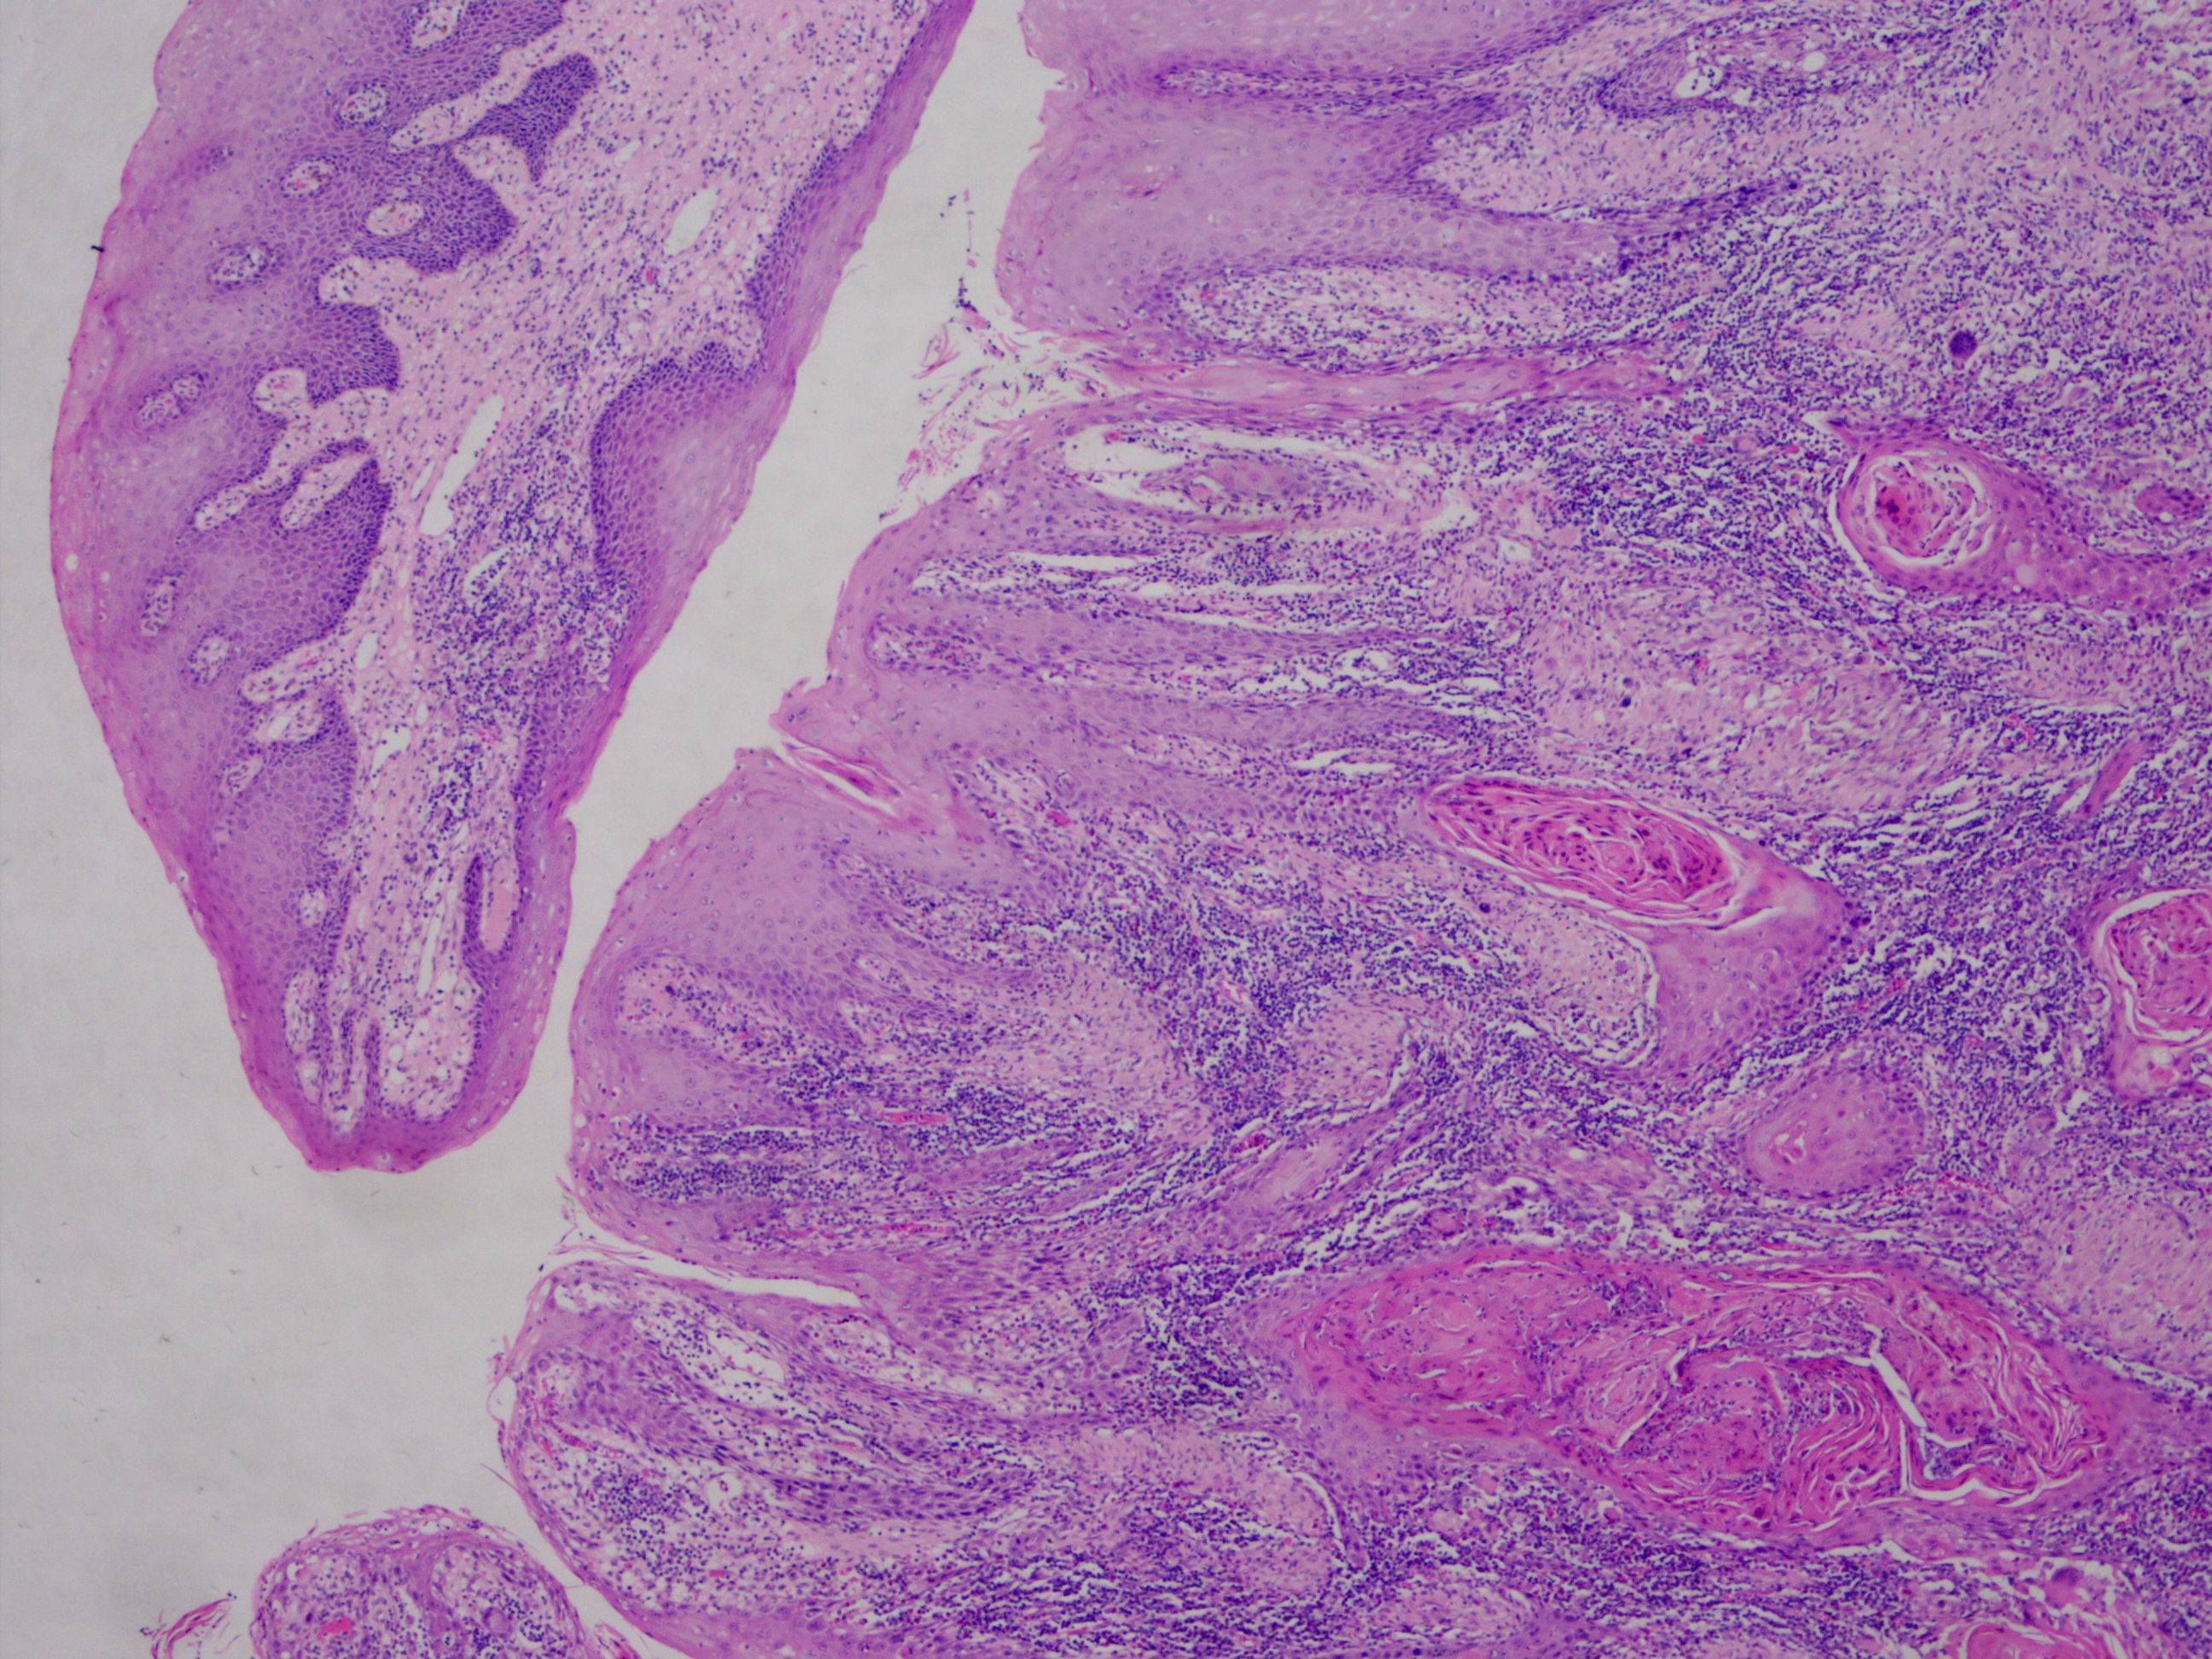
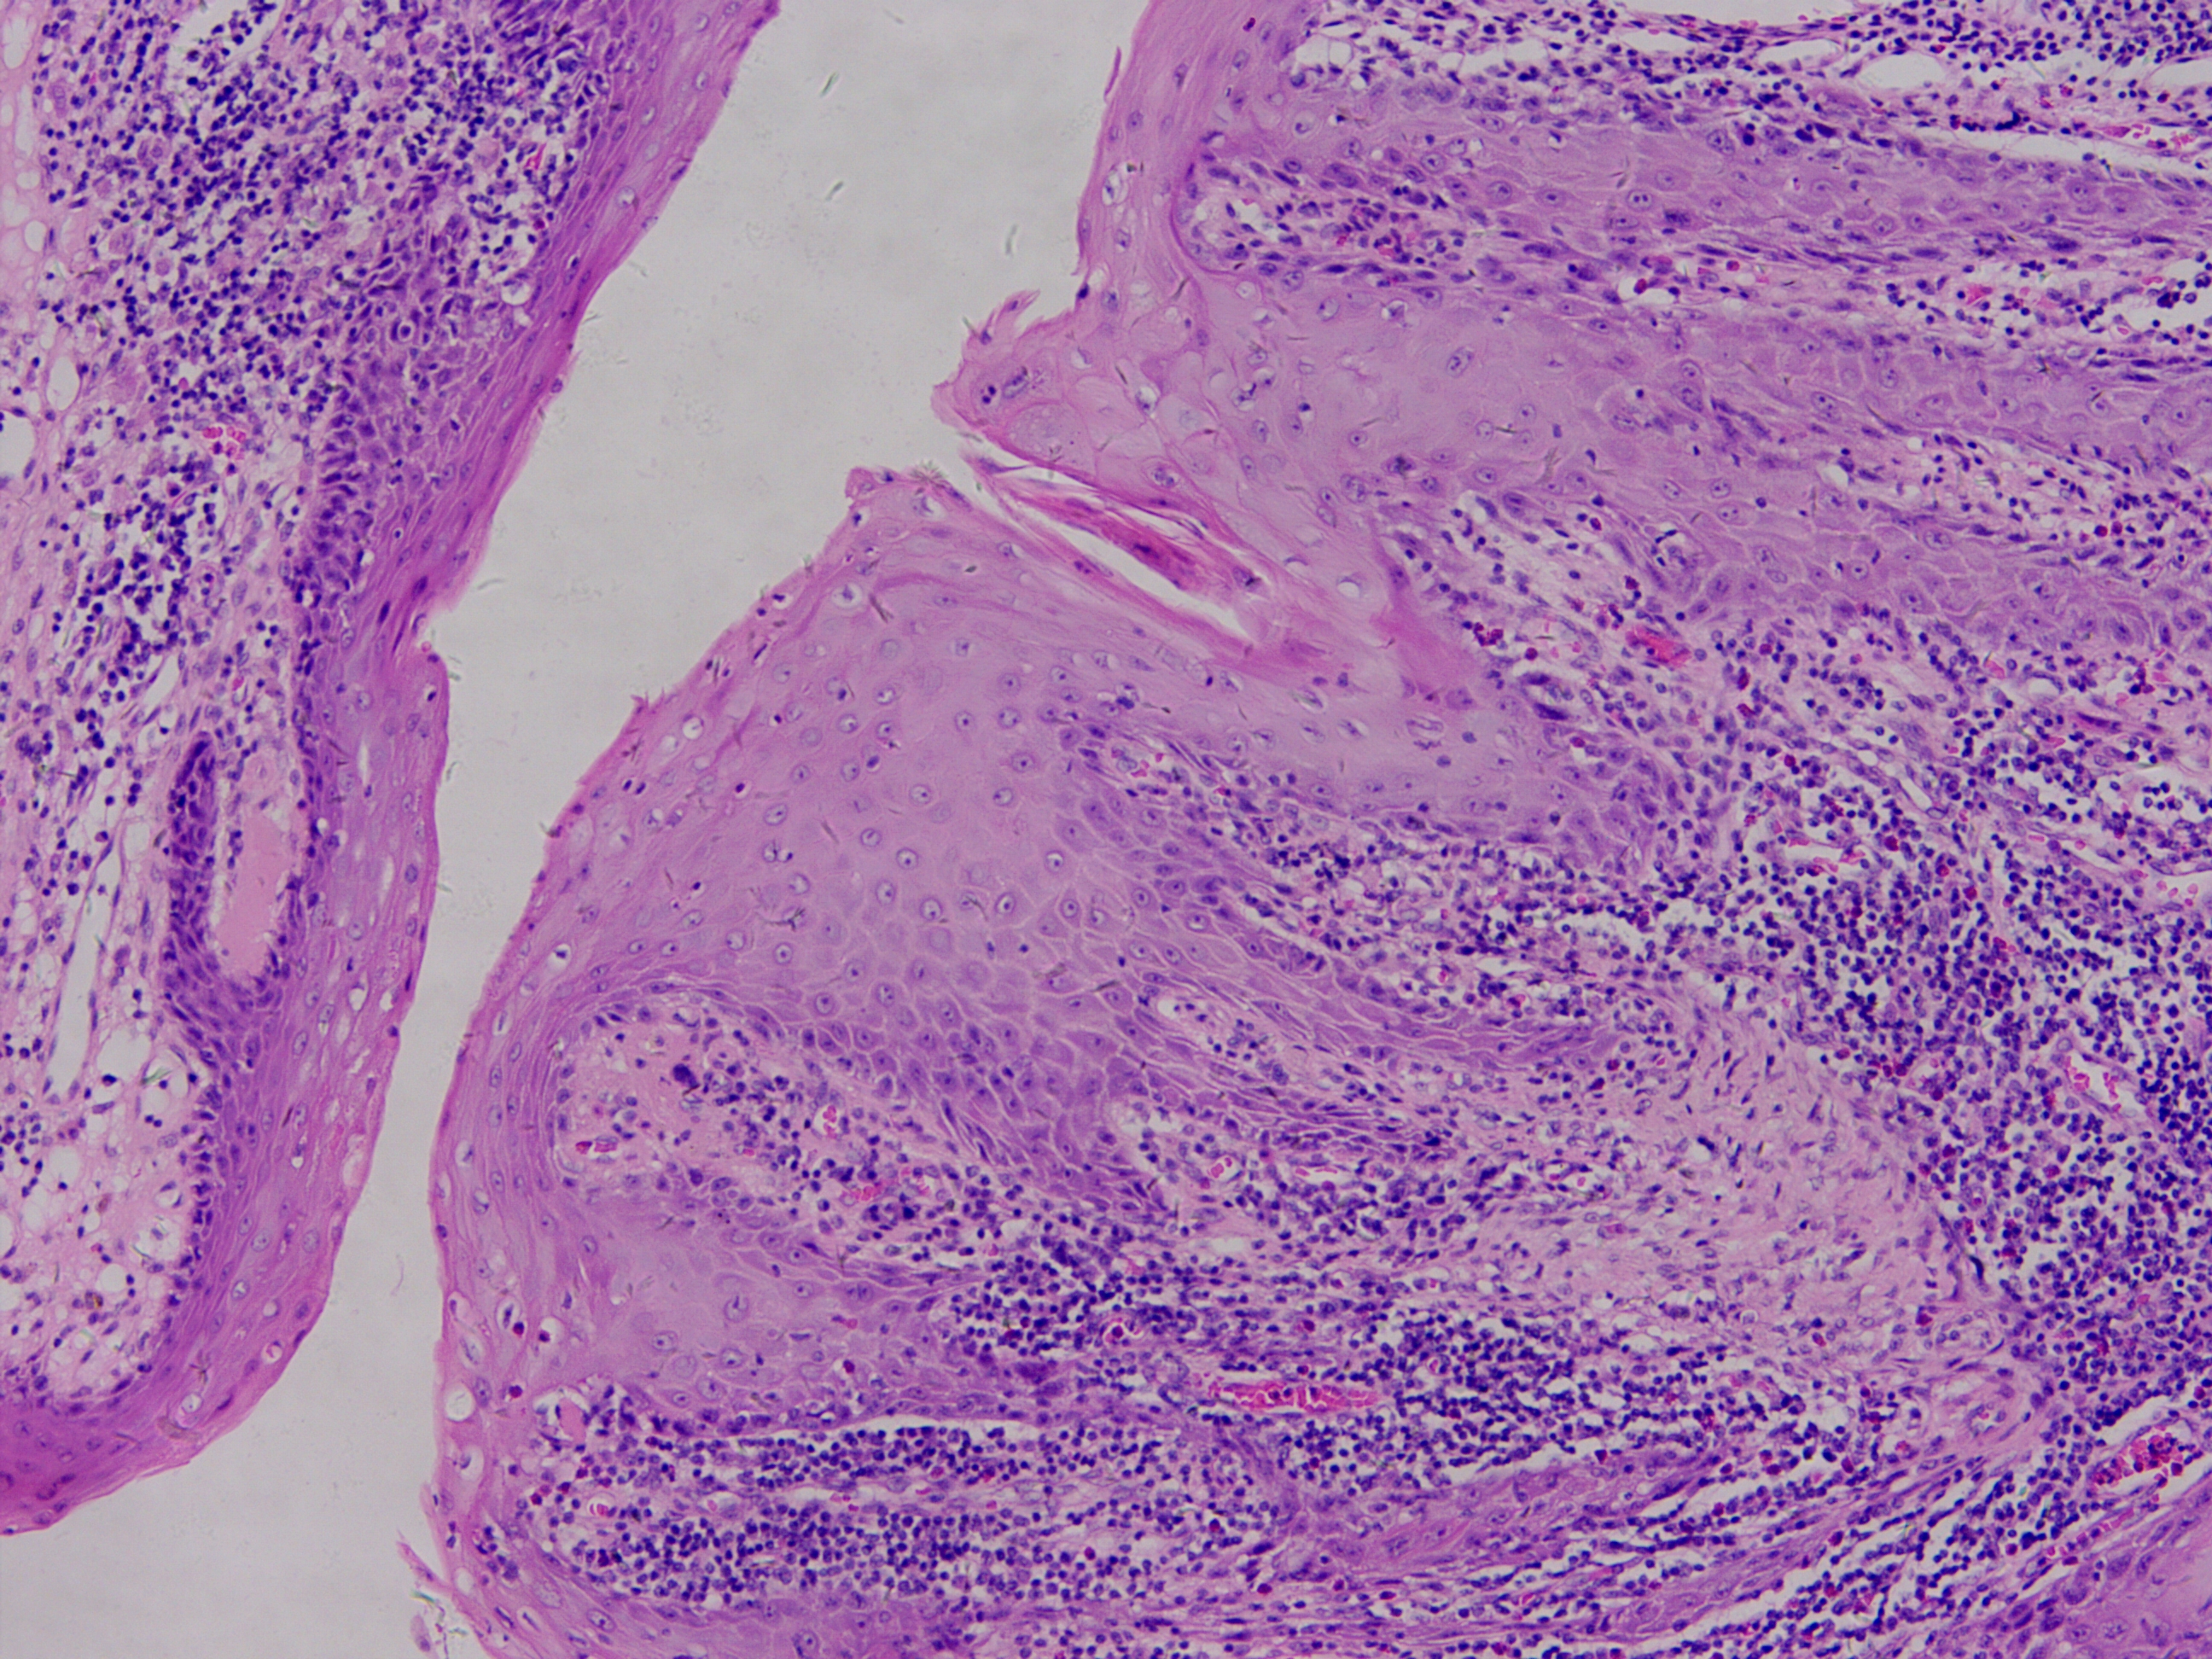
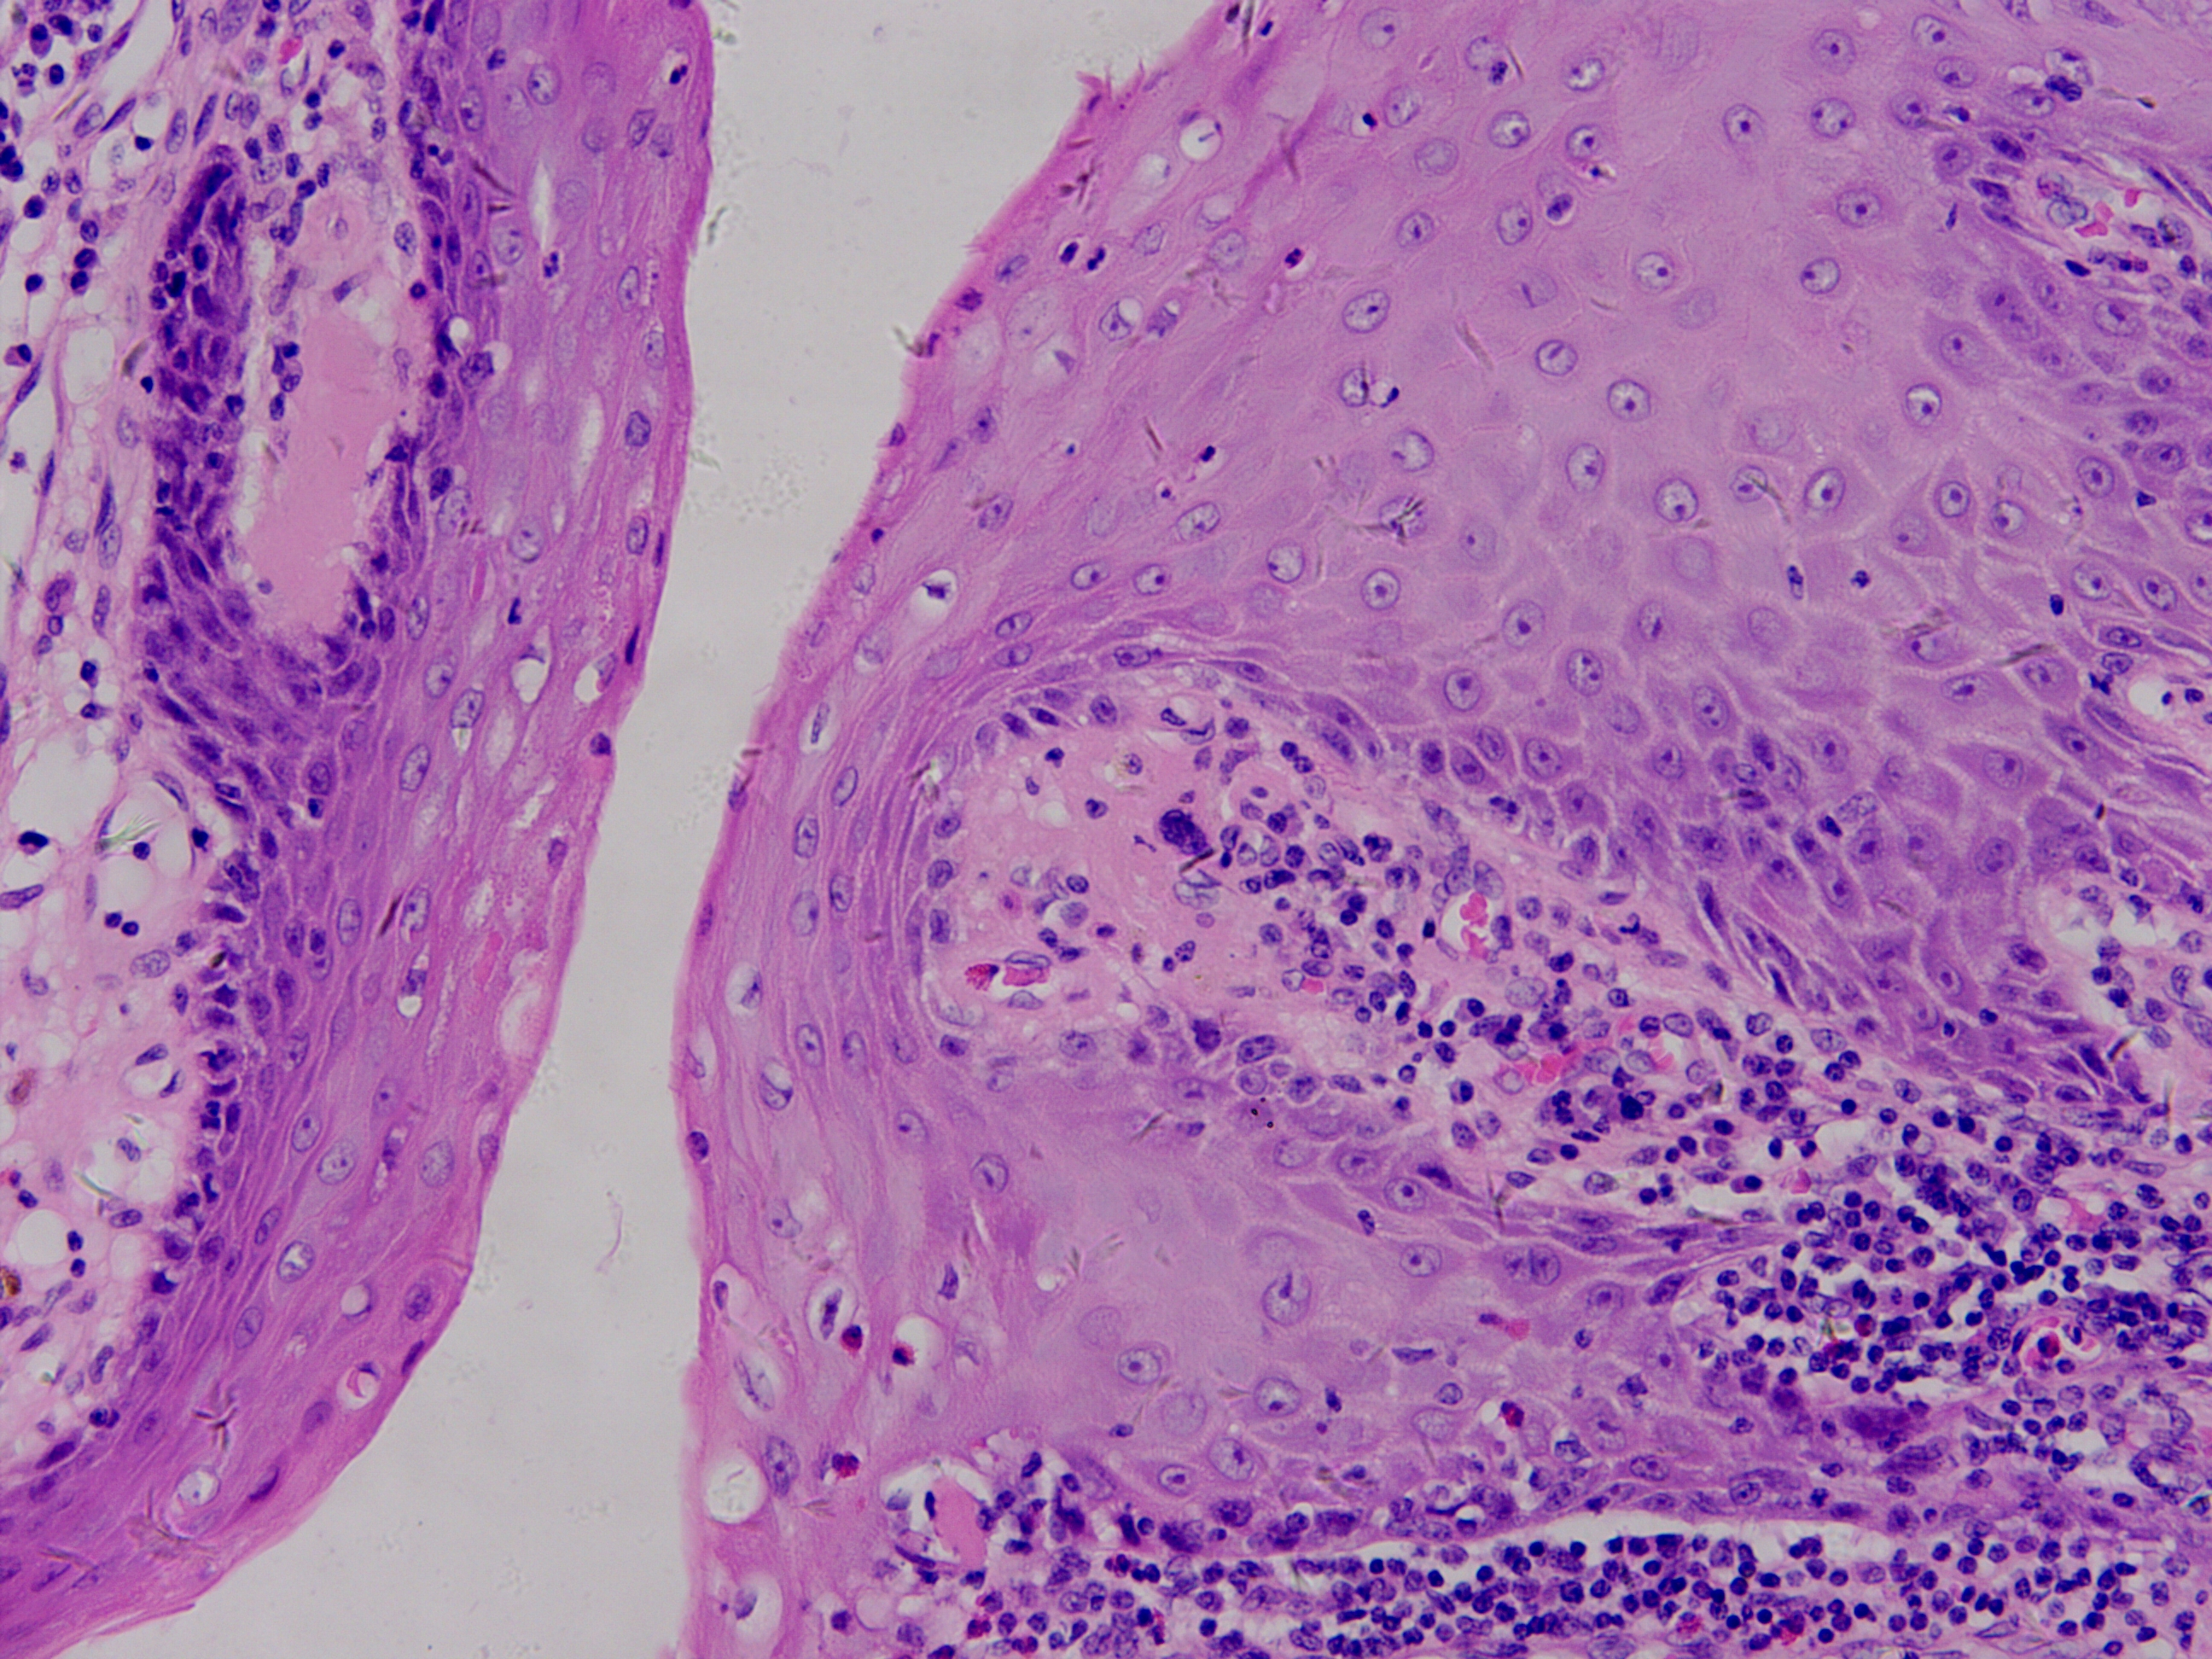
Histology of a lesion of the buccal mucosa (H&E). The pathologist photographed the tumor at total magnifications of 40×, 100× and 200×, in that order.
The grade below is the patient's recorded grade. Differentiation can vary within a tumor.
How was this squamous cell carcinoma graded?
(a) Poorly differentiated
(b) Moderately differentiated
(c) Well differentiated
Moderately differentiated (option b).